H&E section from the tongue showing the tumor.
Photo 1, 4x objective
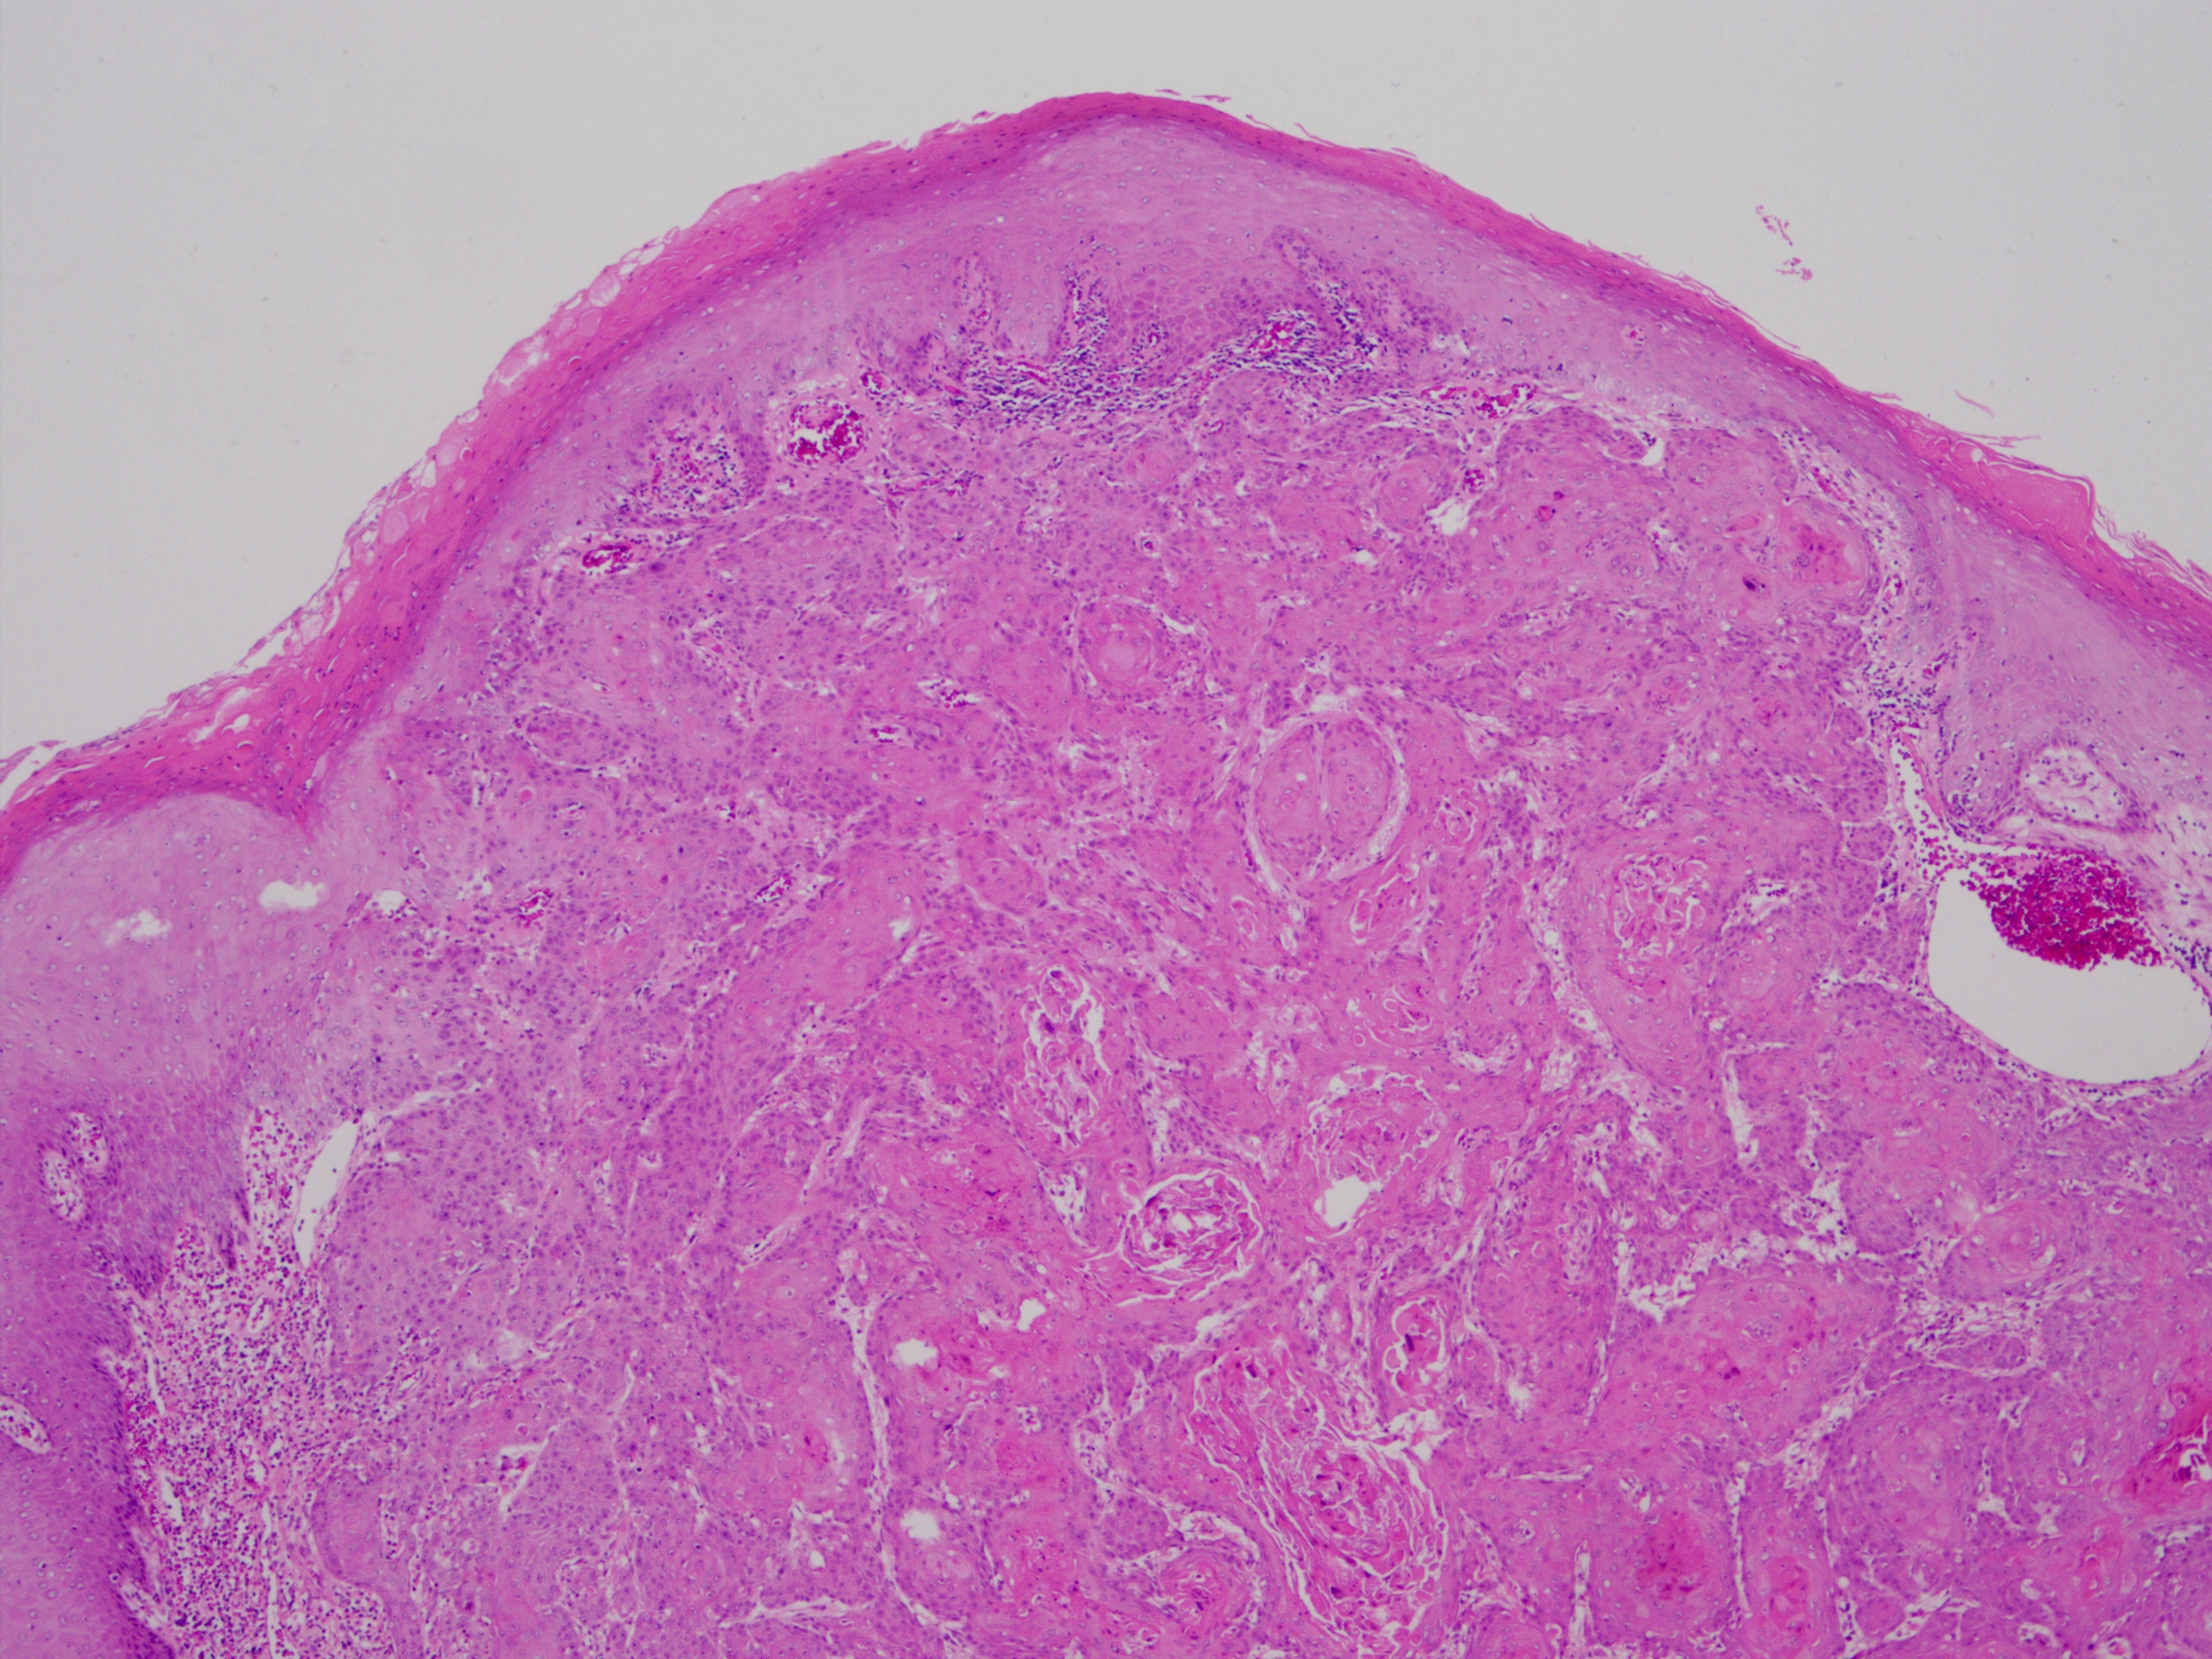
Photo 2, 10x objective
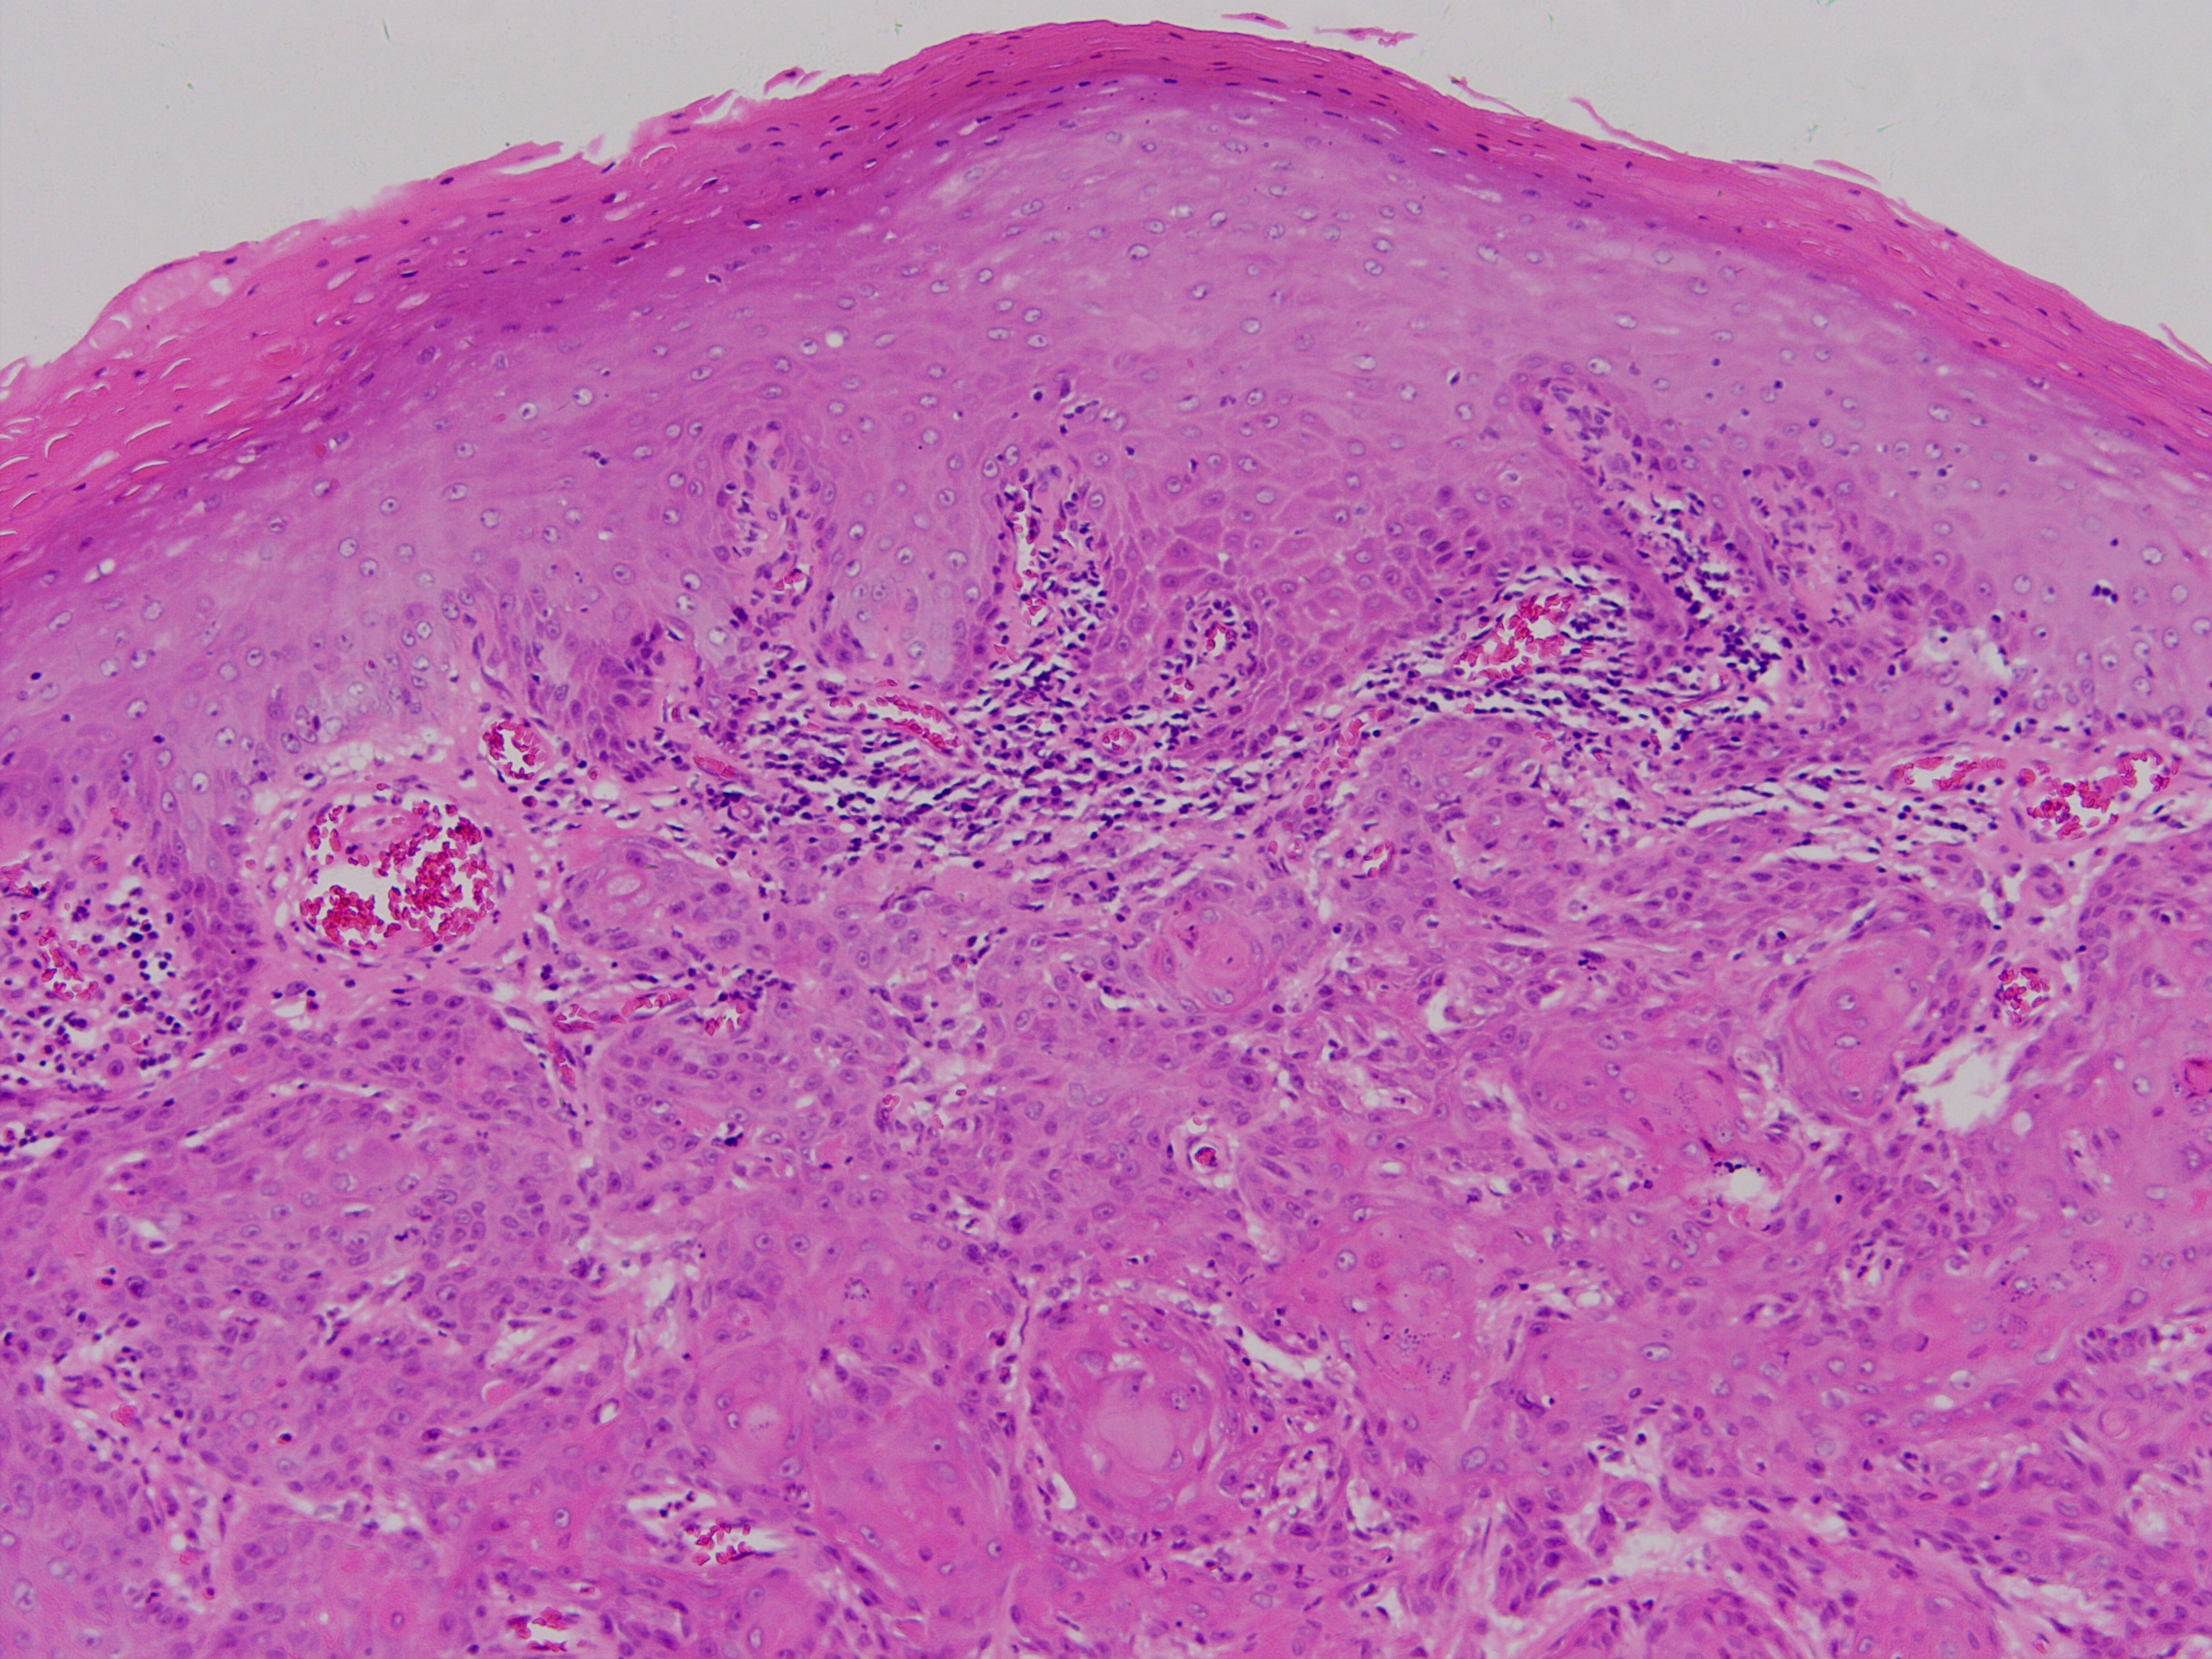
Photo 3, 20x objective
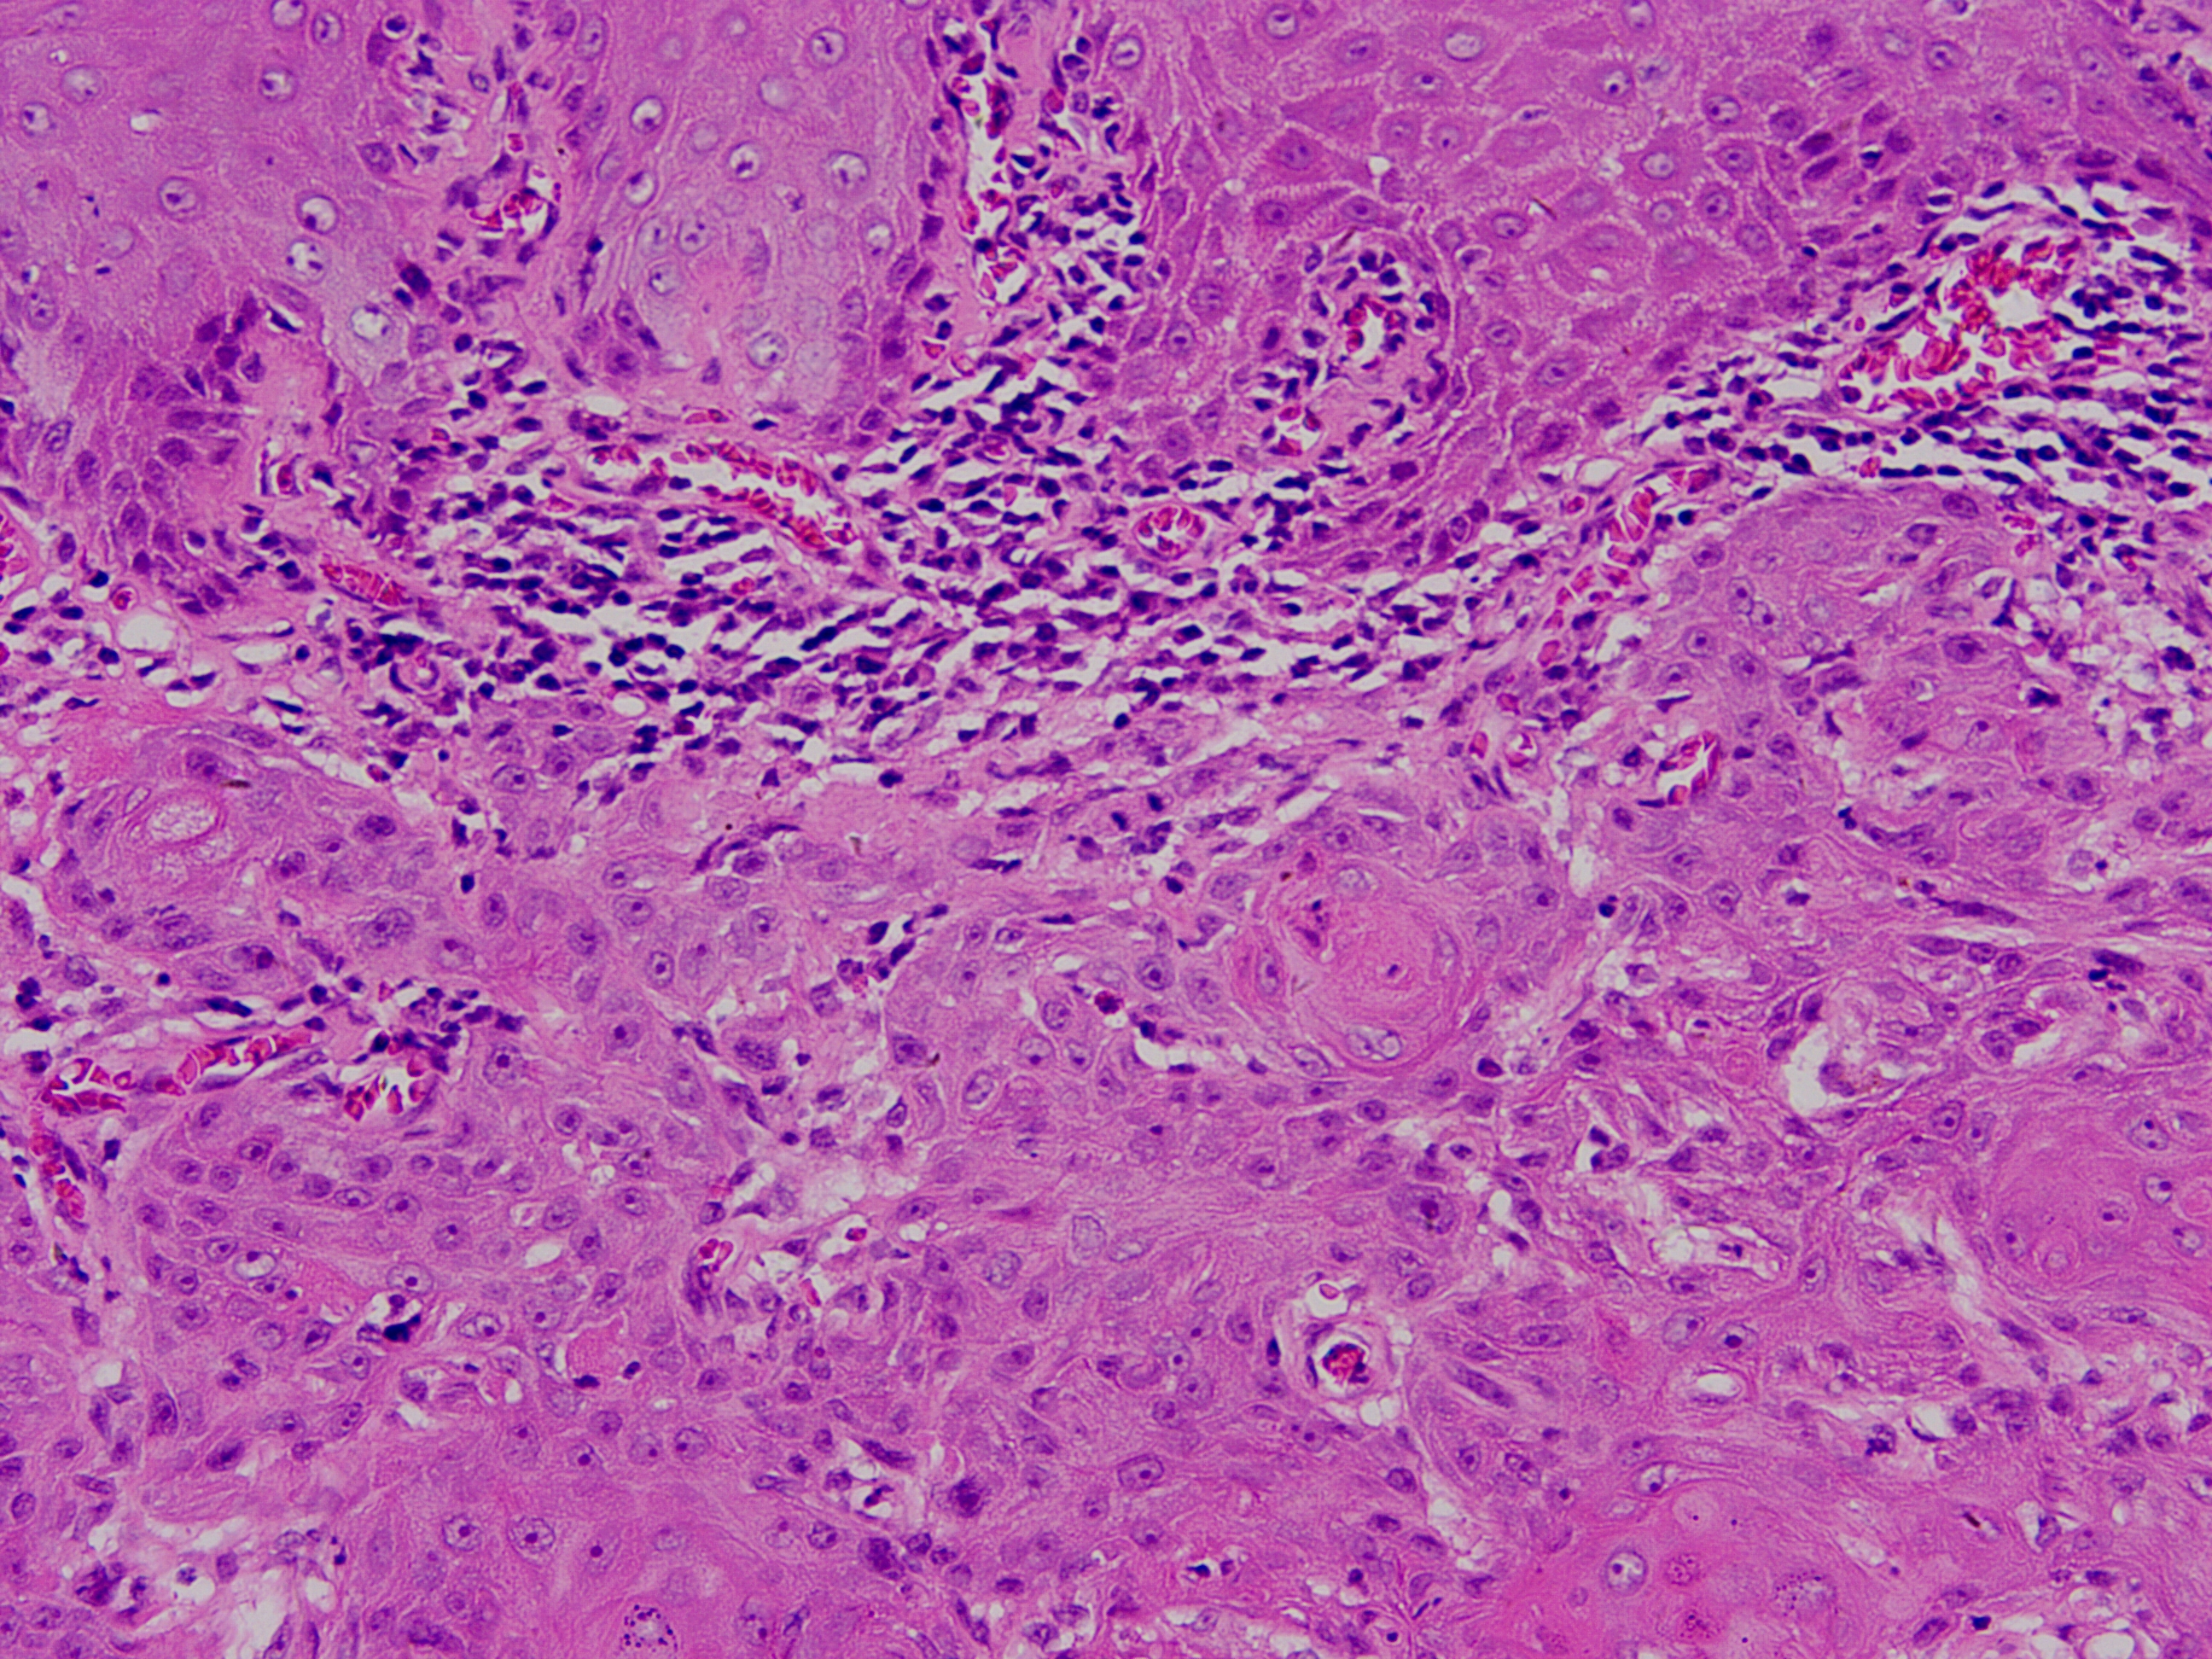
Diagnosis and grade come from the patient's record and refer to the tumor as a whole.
Diagnosis: squamous cell carcinoma
Histologic grade: moderately differentiated